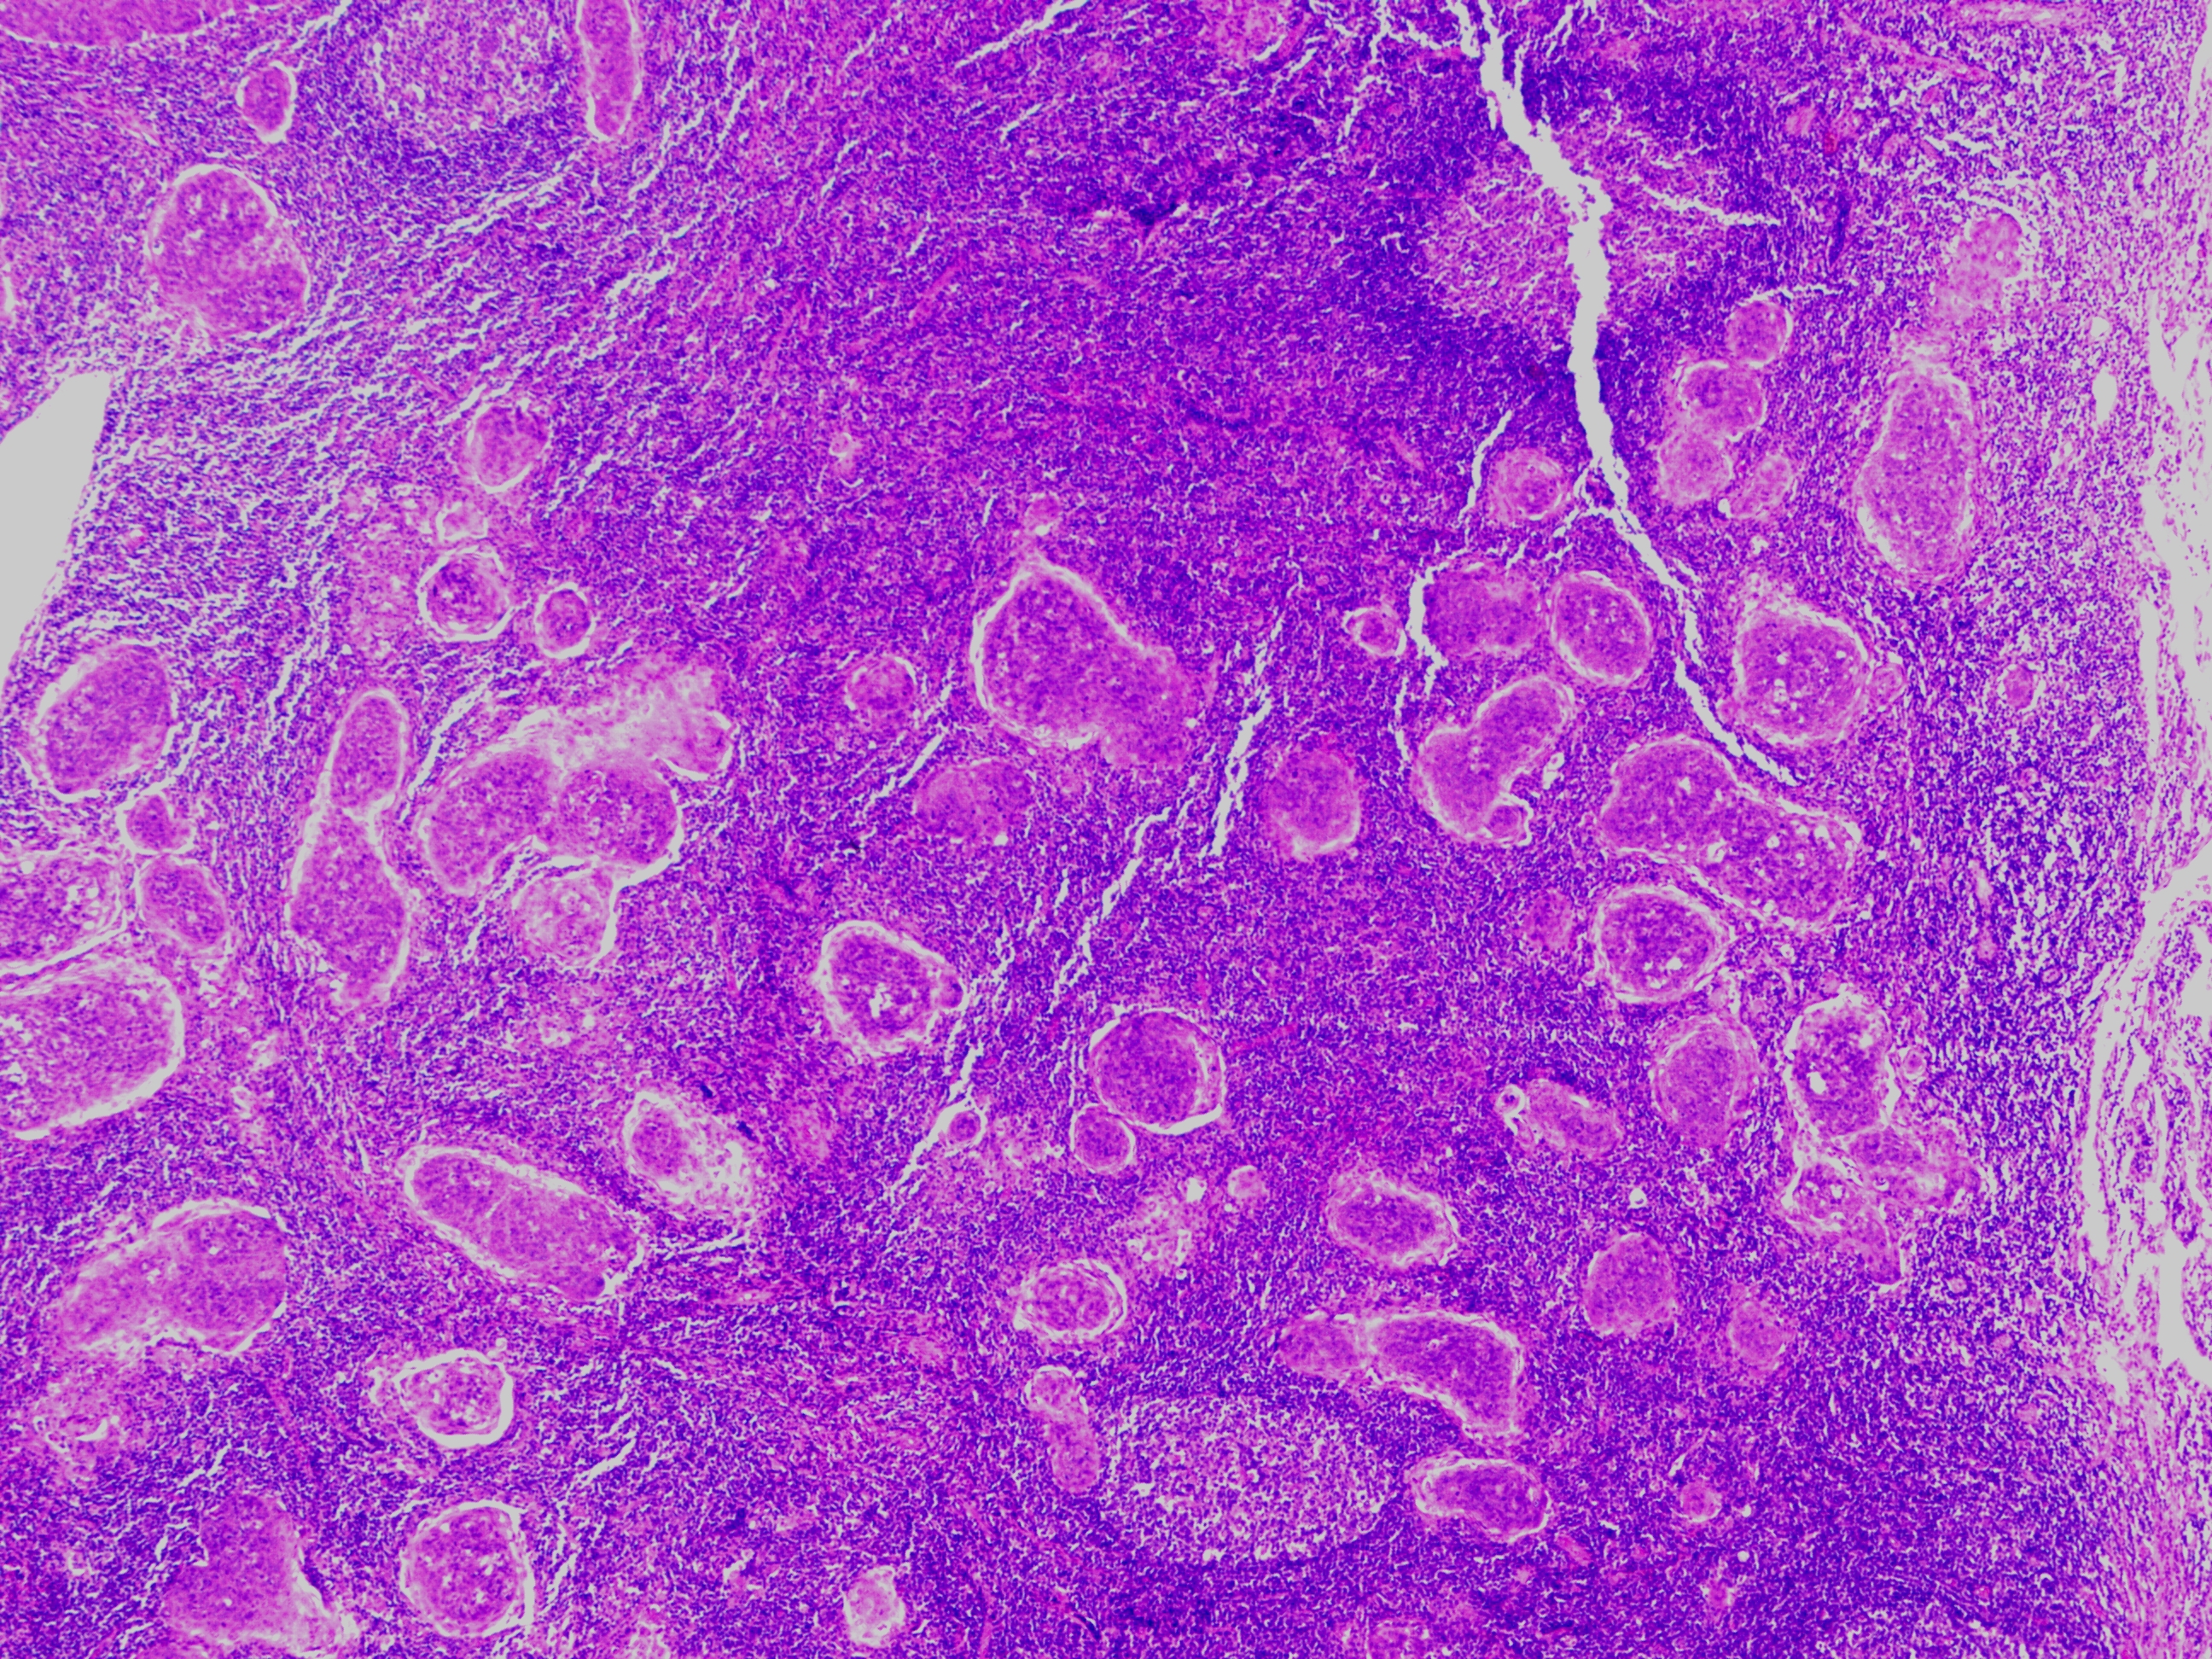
Figure 1. H&E, original magnification x40.
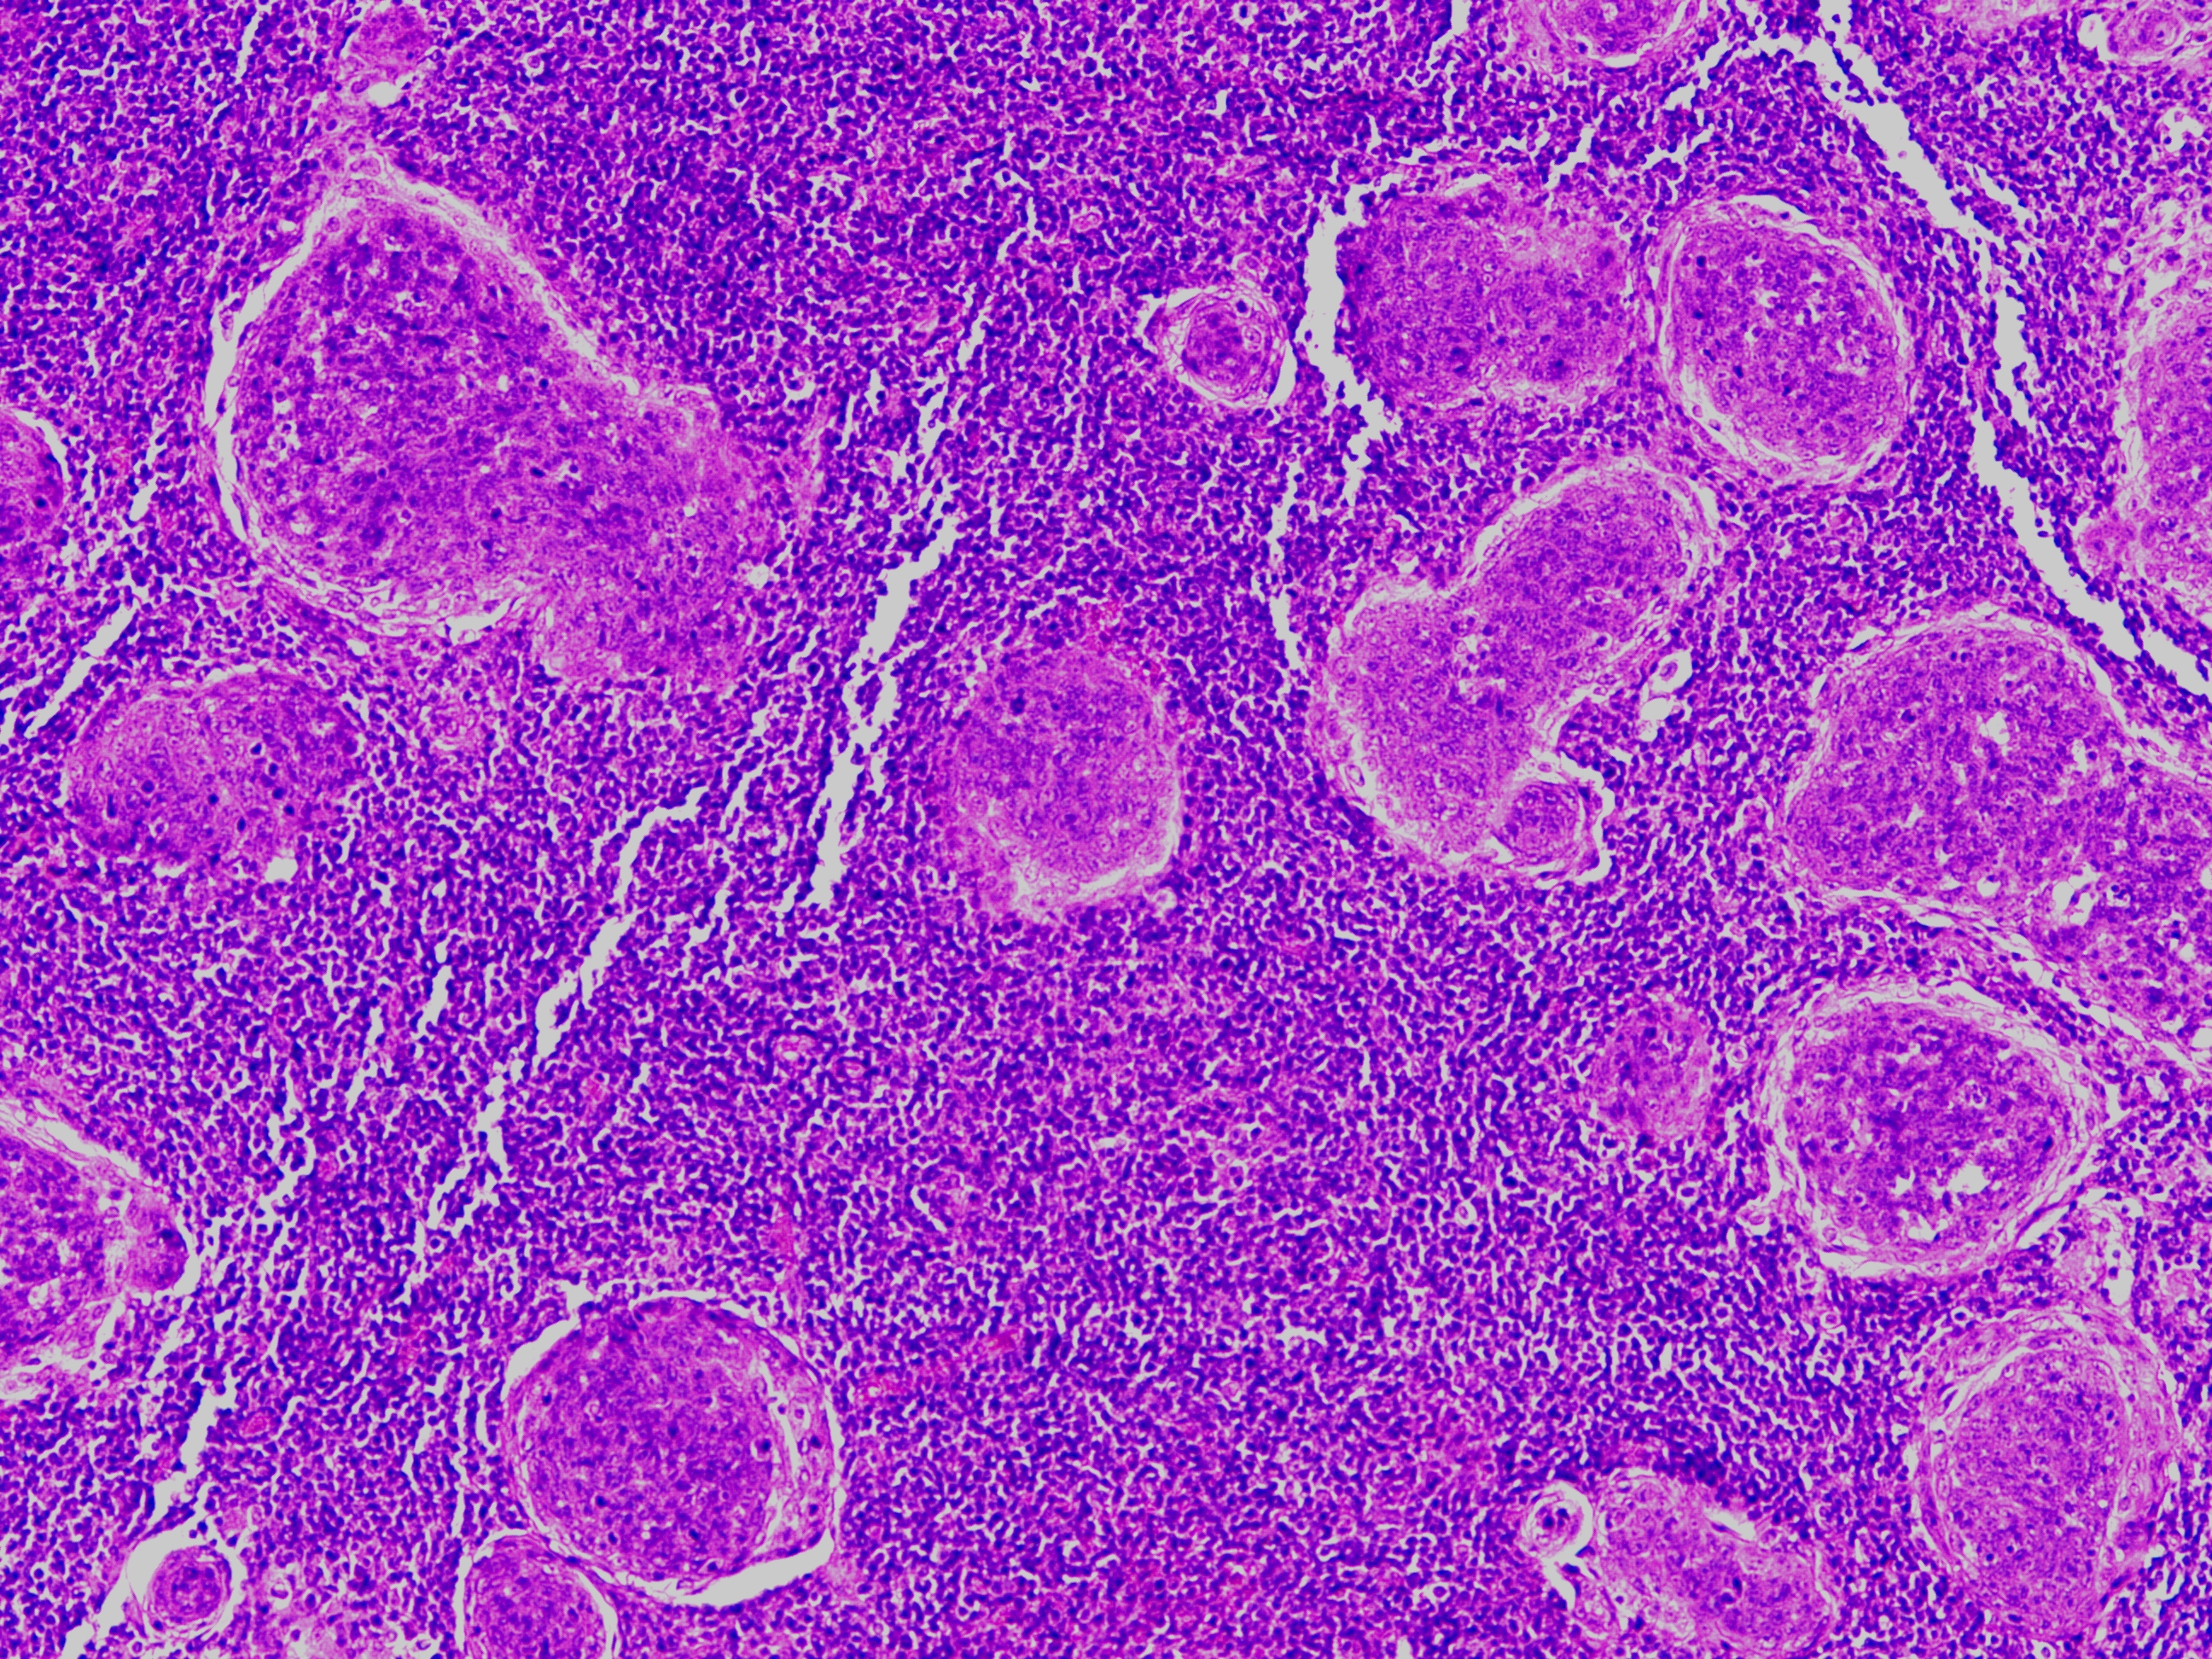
Figure 2. H&E, original magnification x100.
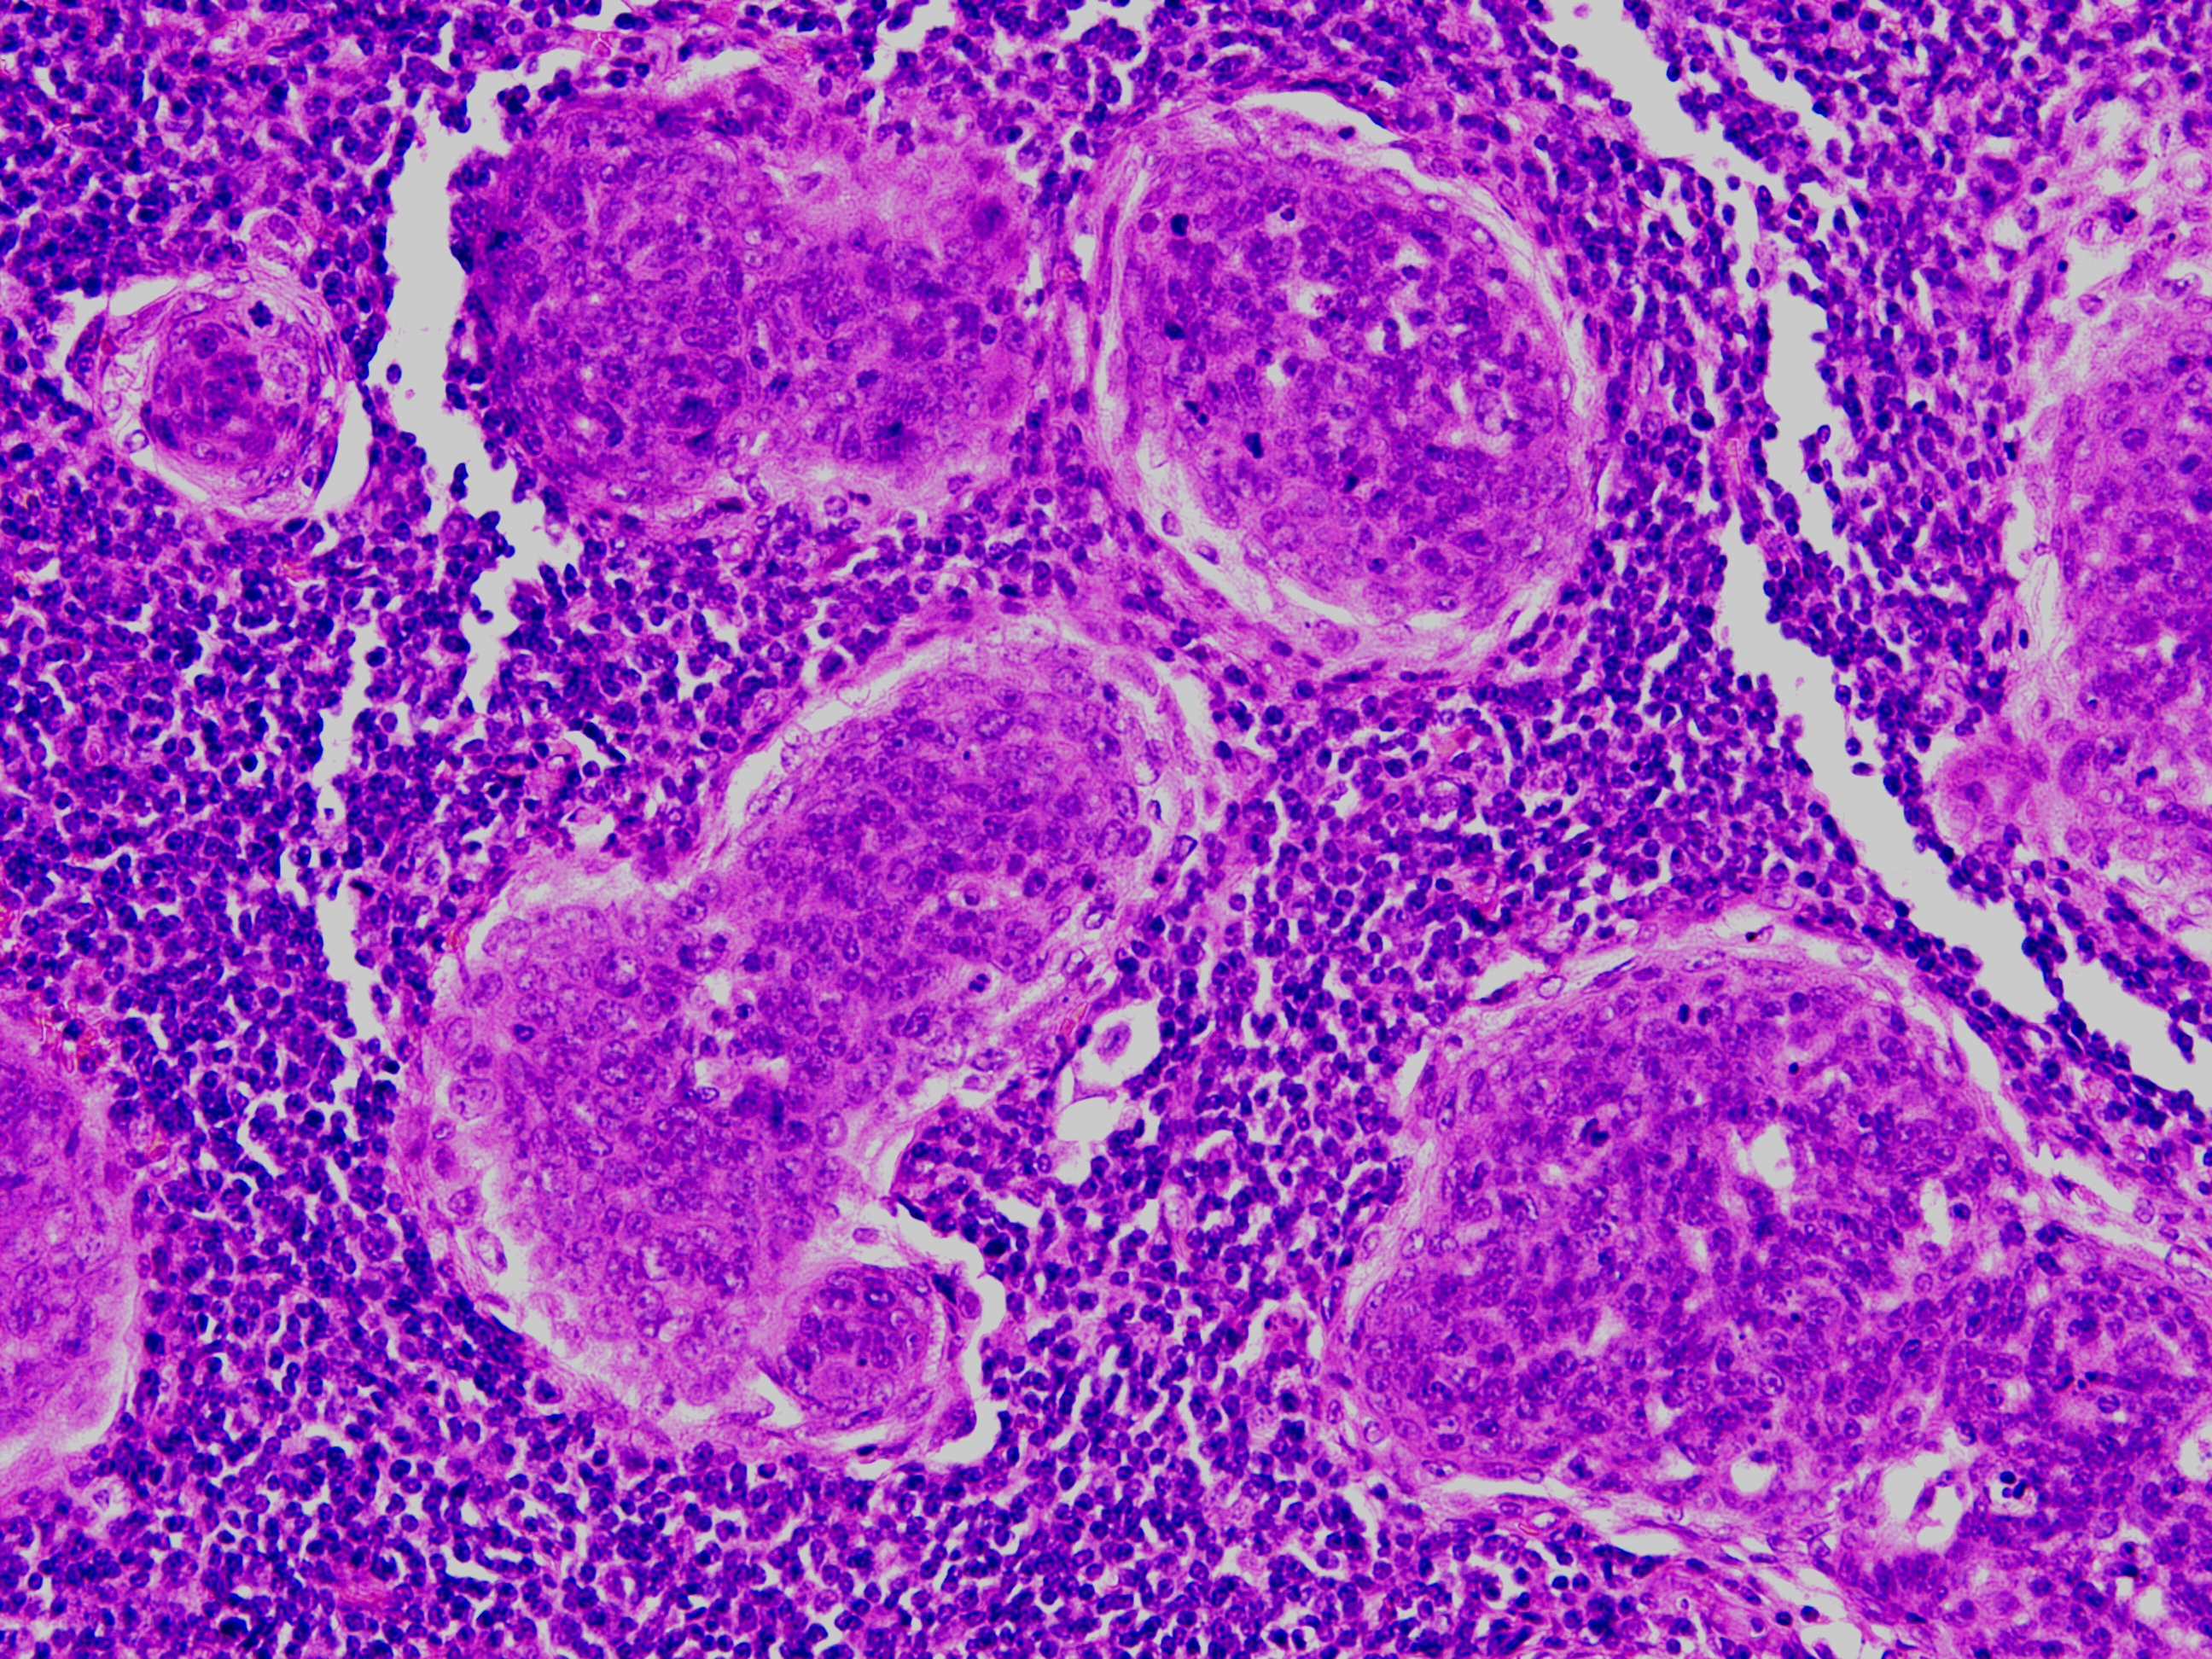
Figure 3. H&E, original magnification x200.
Three microscope photos: a lesion removed from the tongue, stained with H&E, showing the tumor core.
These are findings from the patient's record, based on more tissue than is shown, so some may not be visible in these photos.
The diagnosis is oral squamous cell carcinoma, poorly differentiated. There is no record of perineural invasion, intravascular tumor emboli or lymph node metastasis. The record gives the resection margin as negative.